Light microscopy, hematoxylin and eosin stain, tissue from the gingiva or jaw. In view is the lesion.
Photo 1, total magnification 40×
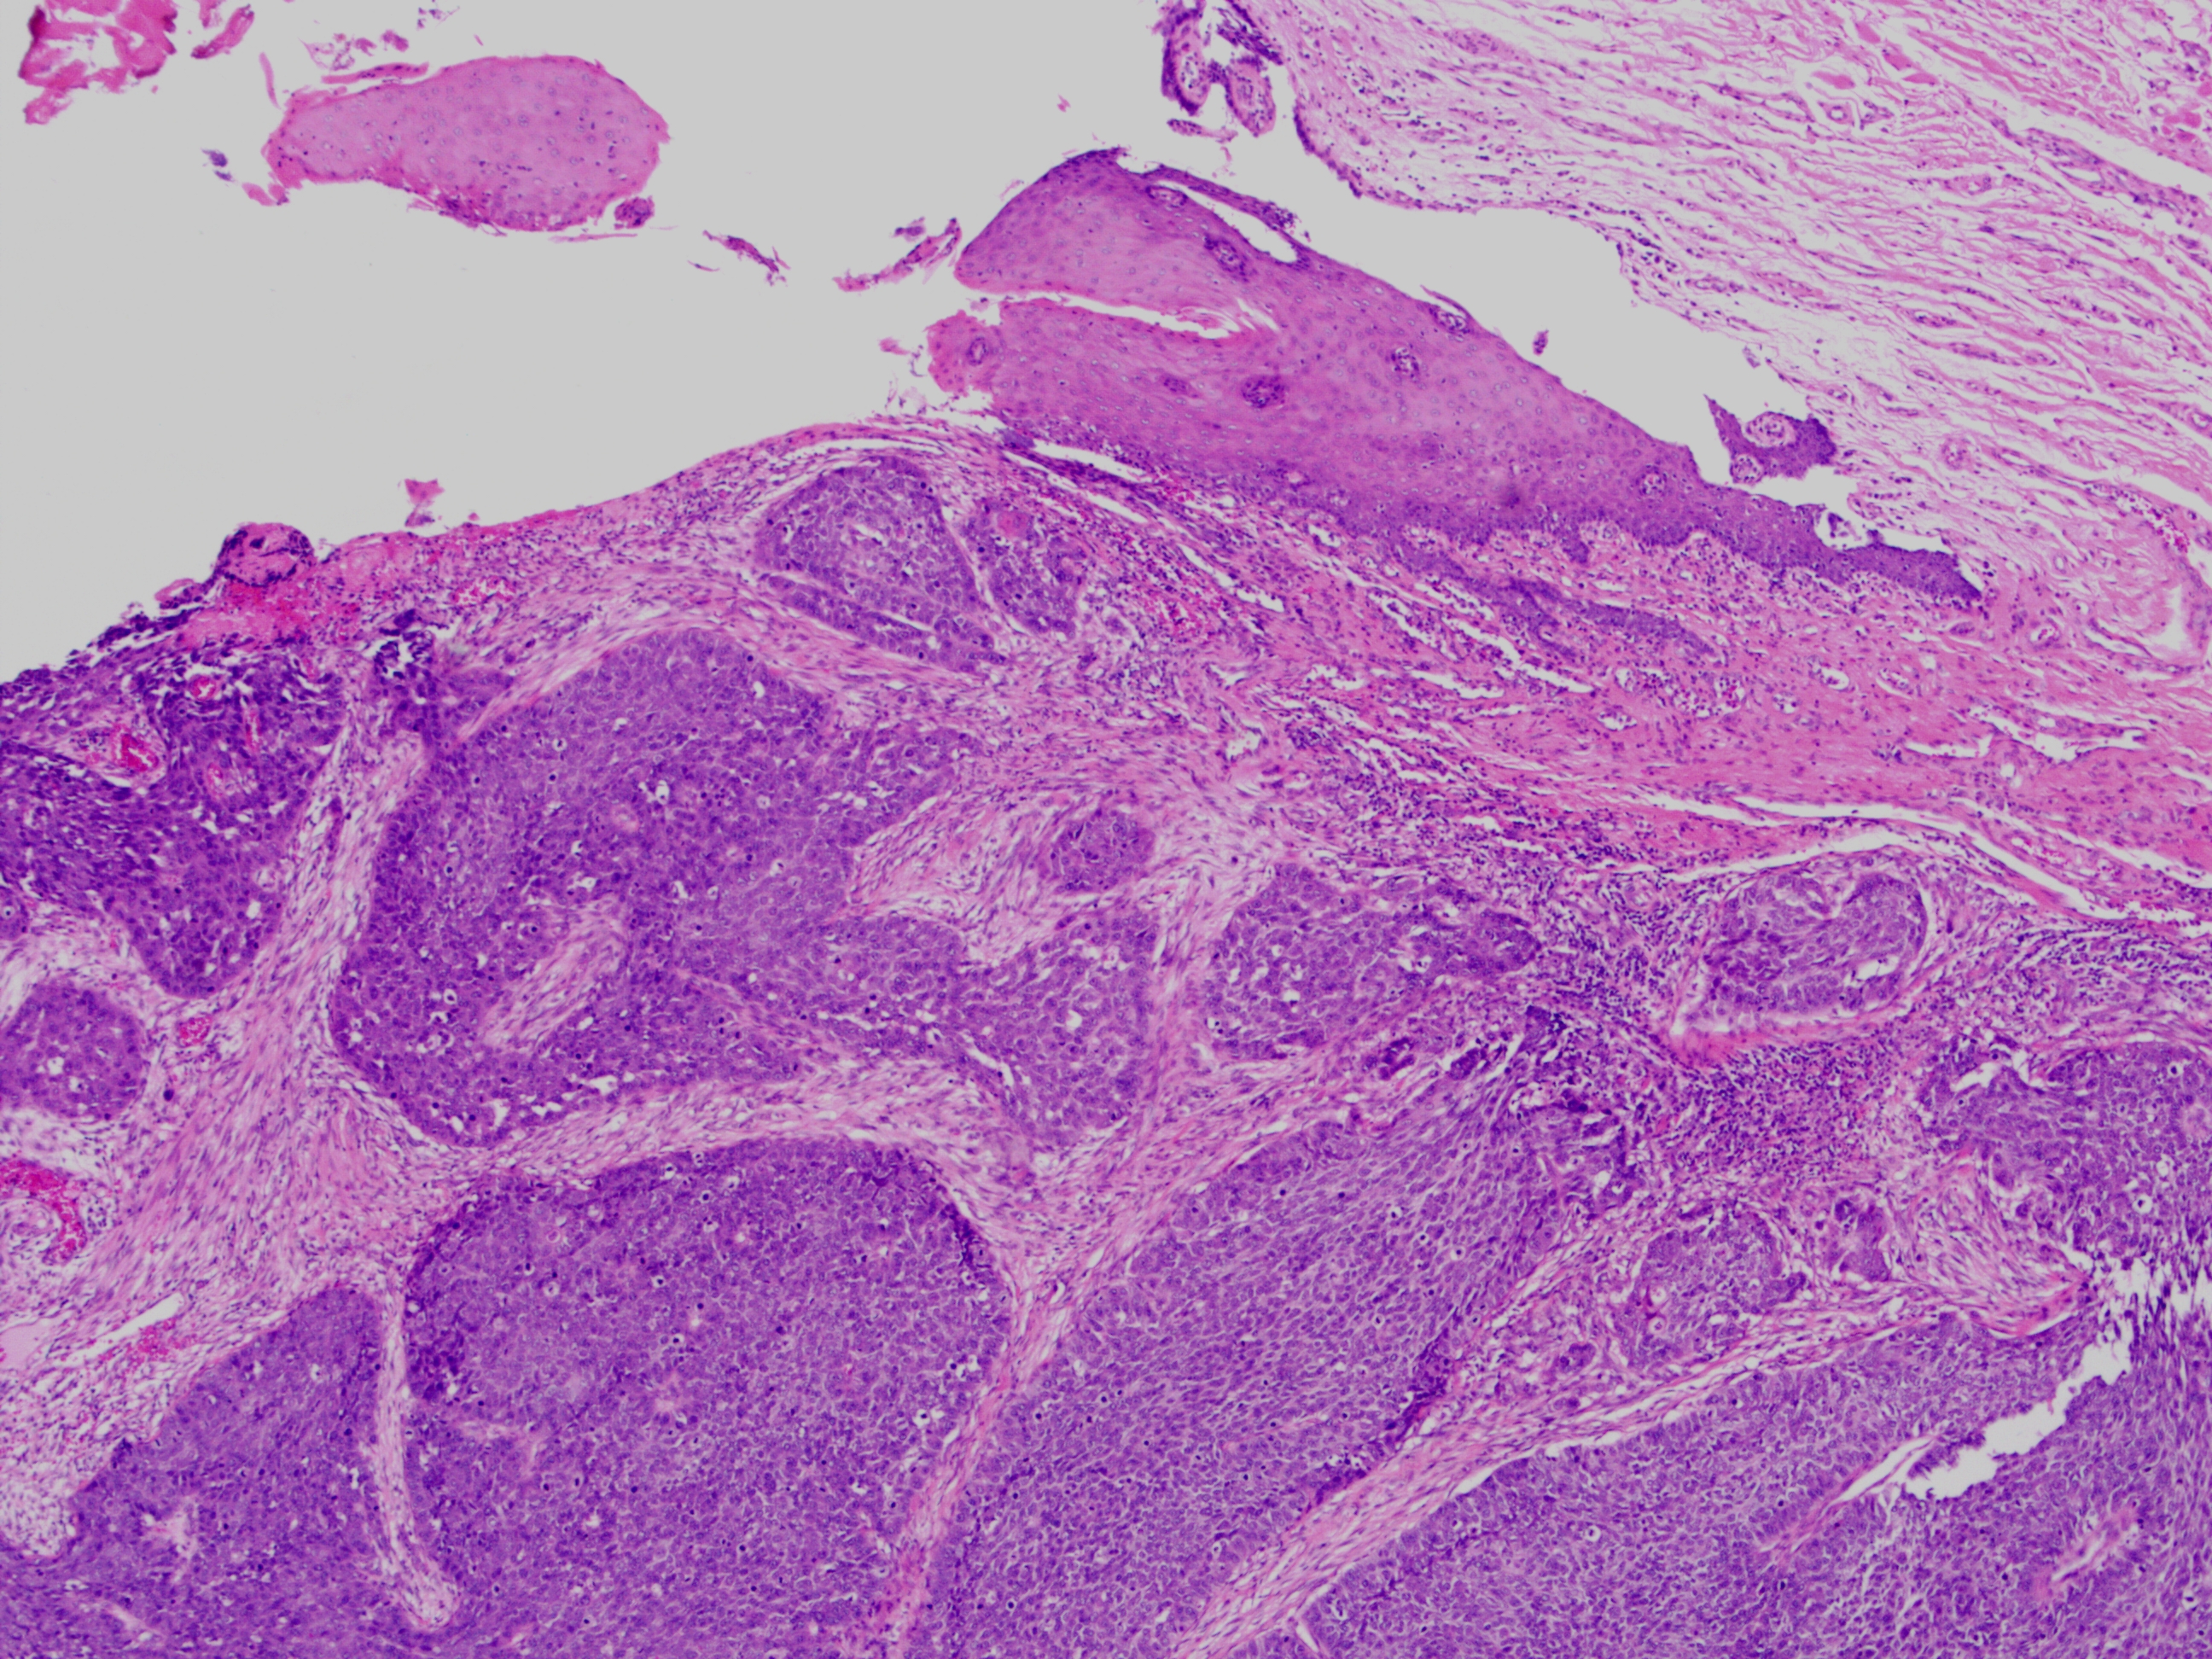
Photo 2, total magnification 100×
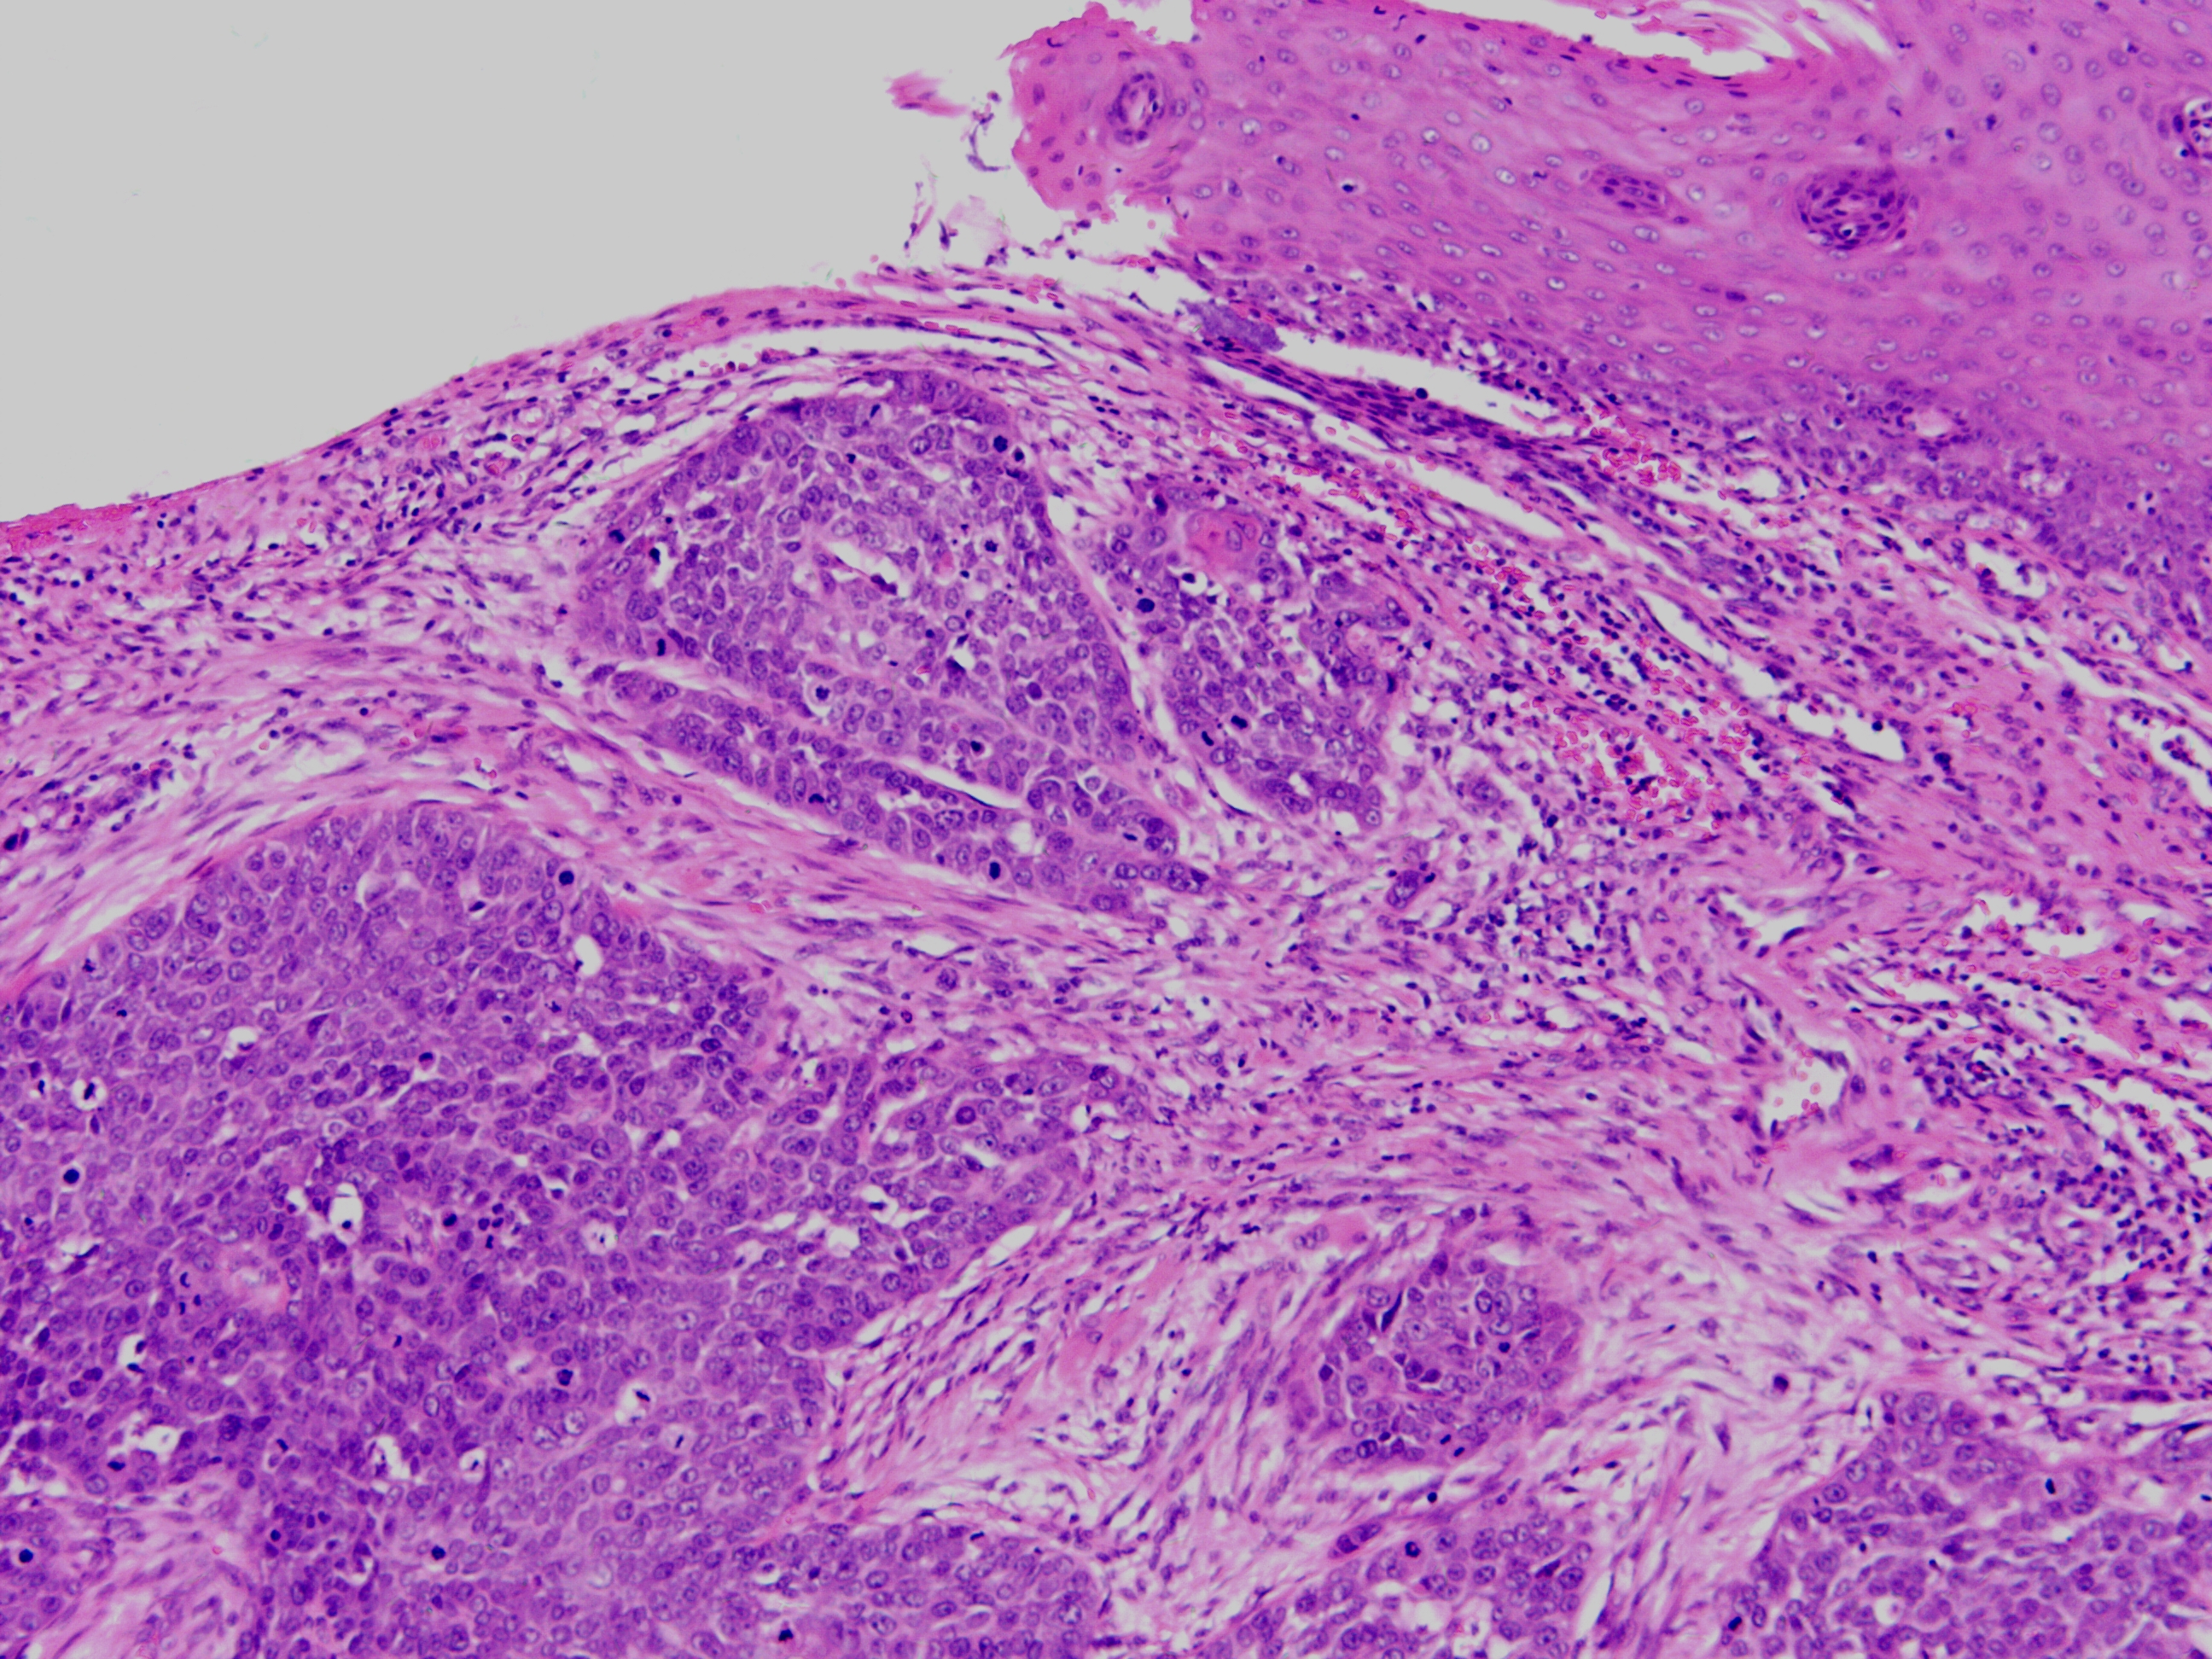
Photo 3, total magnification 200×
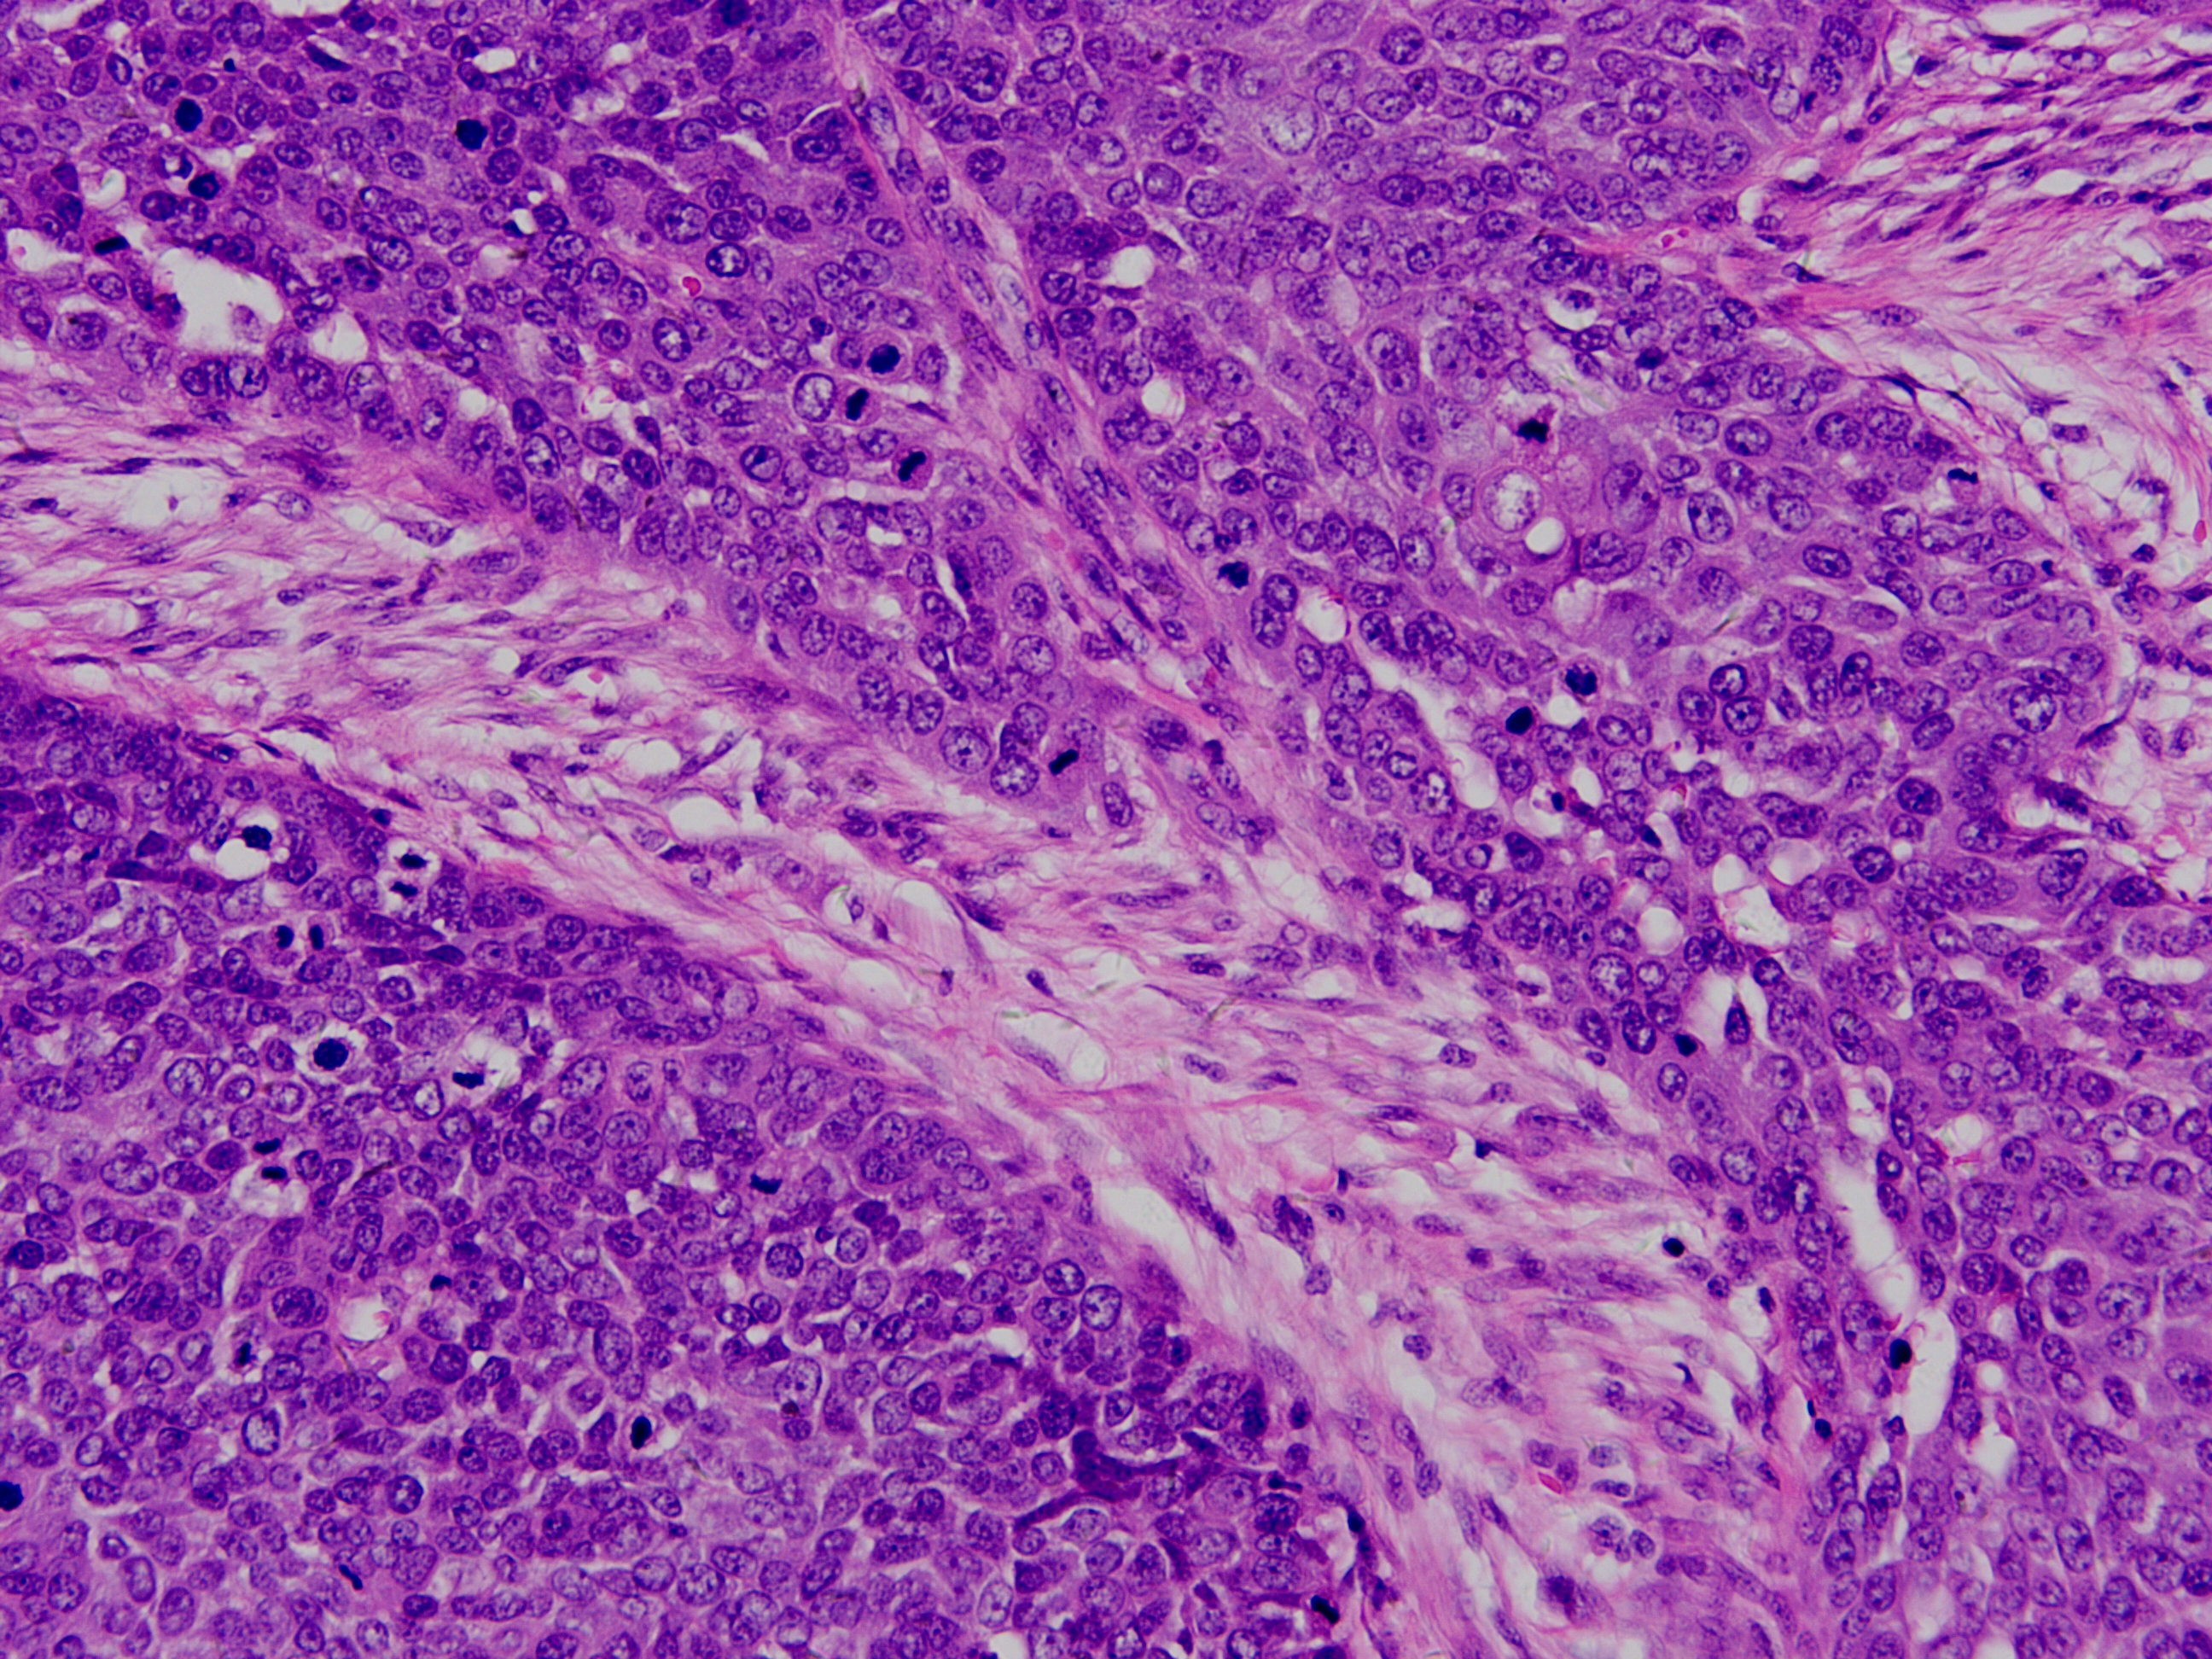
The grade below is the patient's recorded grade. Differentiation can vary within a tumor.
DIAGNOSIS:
Poorly differentiated squamous cell carcinoma of the gingiva or jaw.